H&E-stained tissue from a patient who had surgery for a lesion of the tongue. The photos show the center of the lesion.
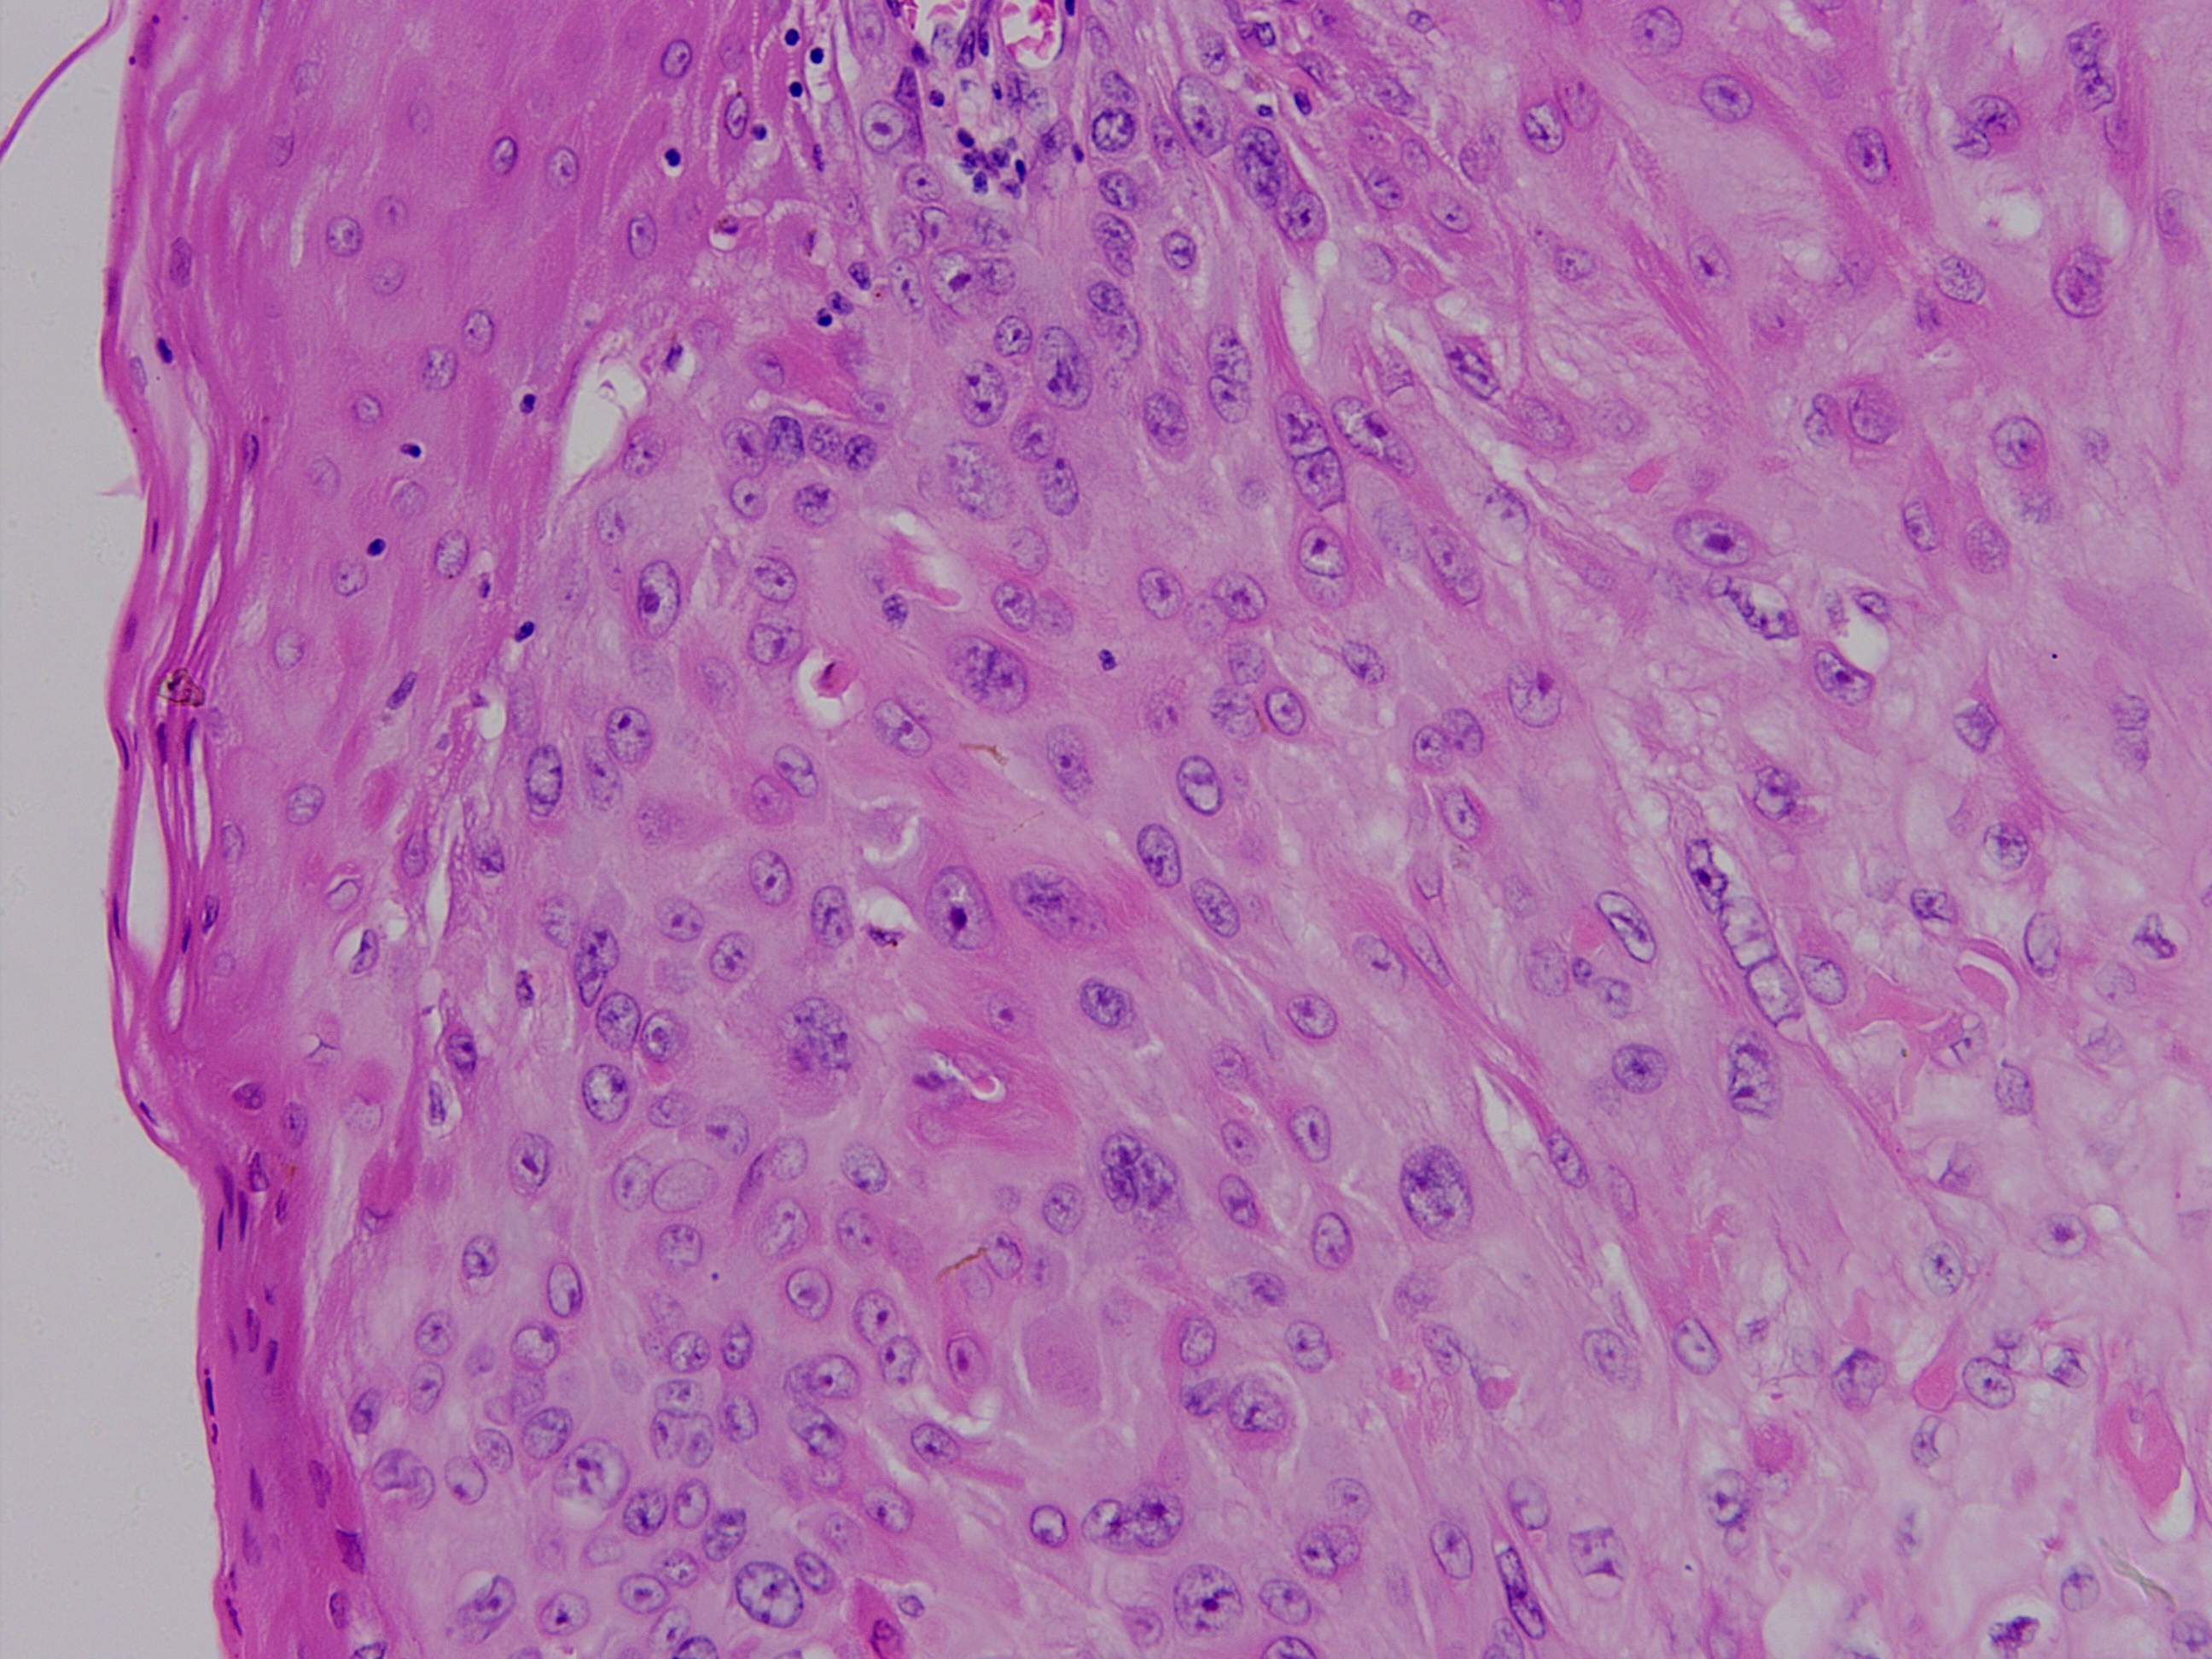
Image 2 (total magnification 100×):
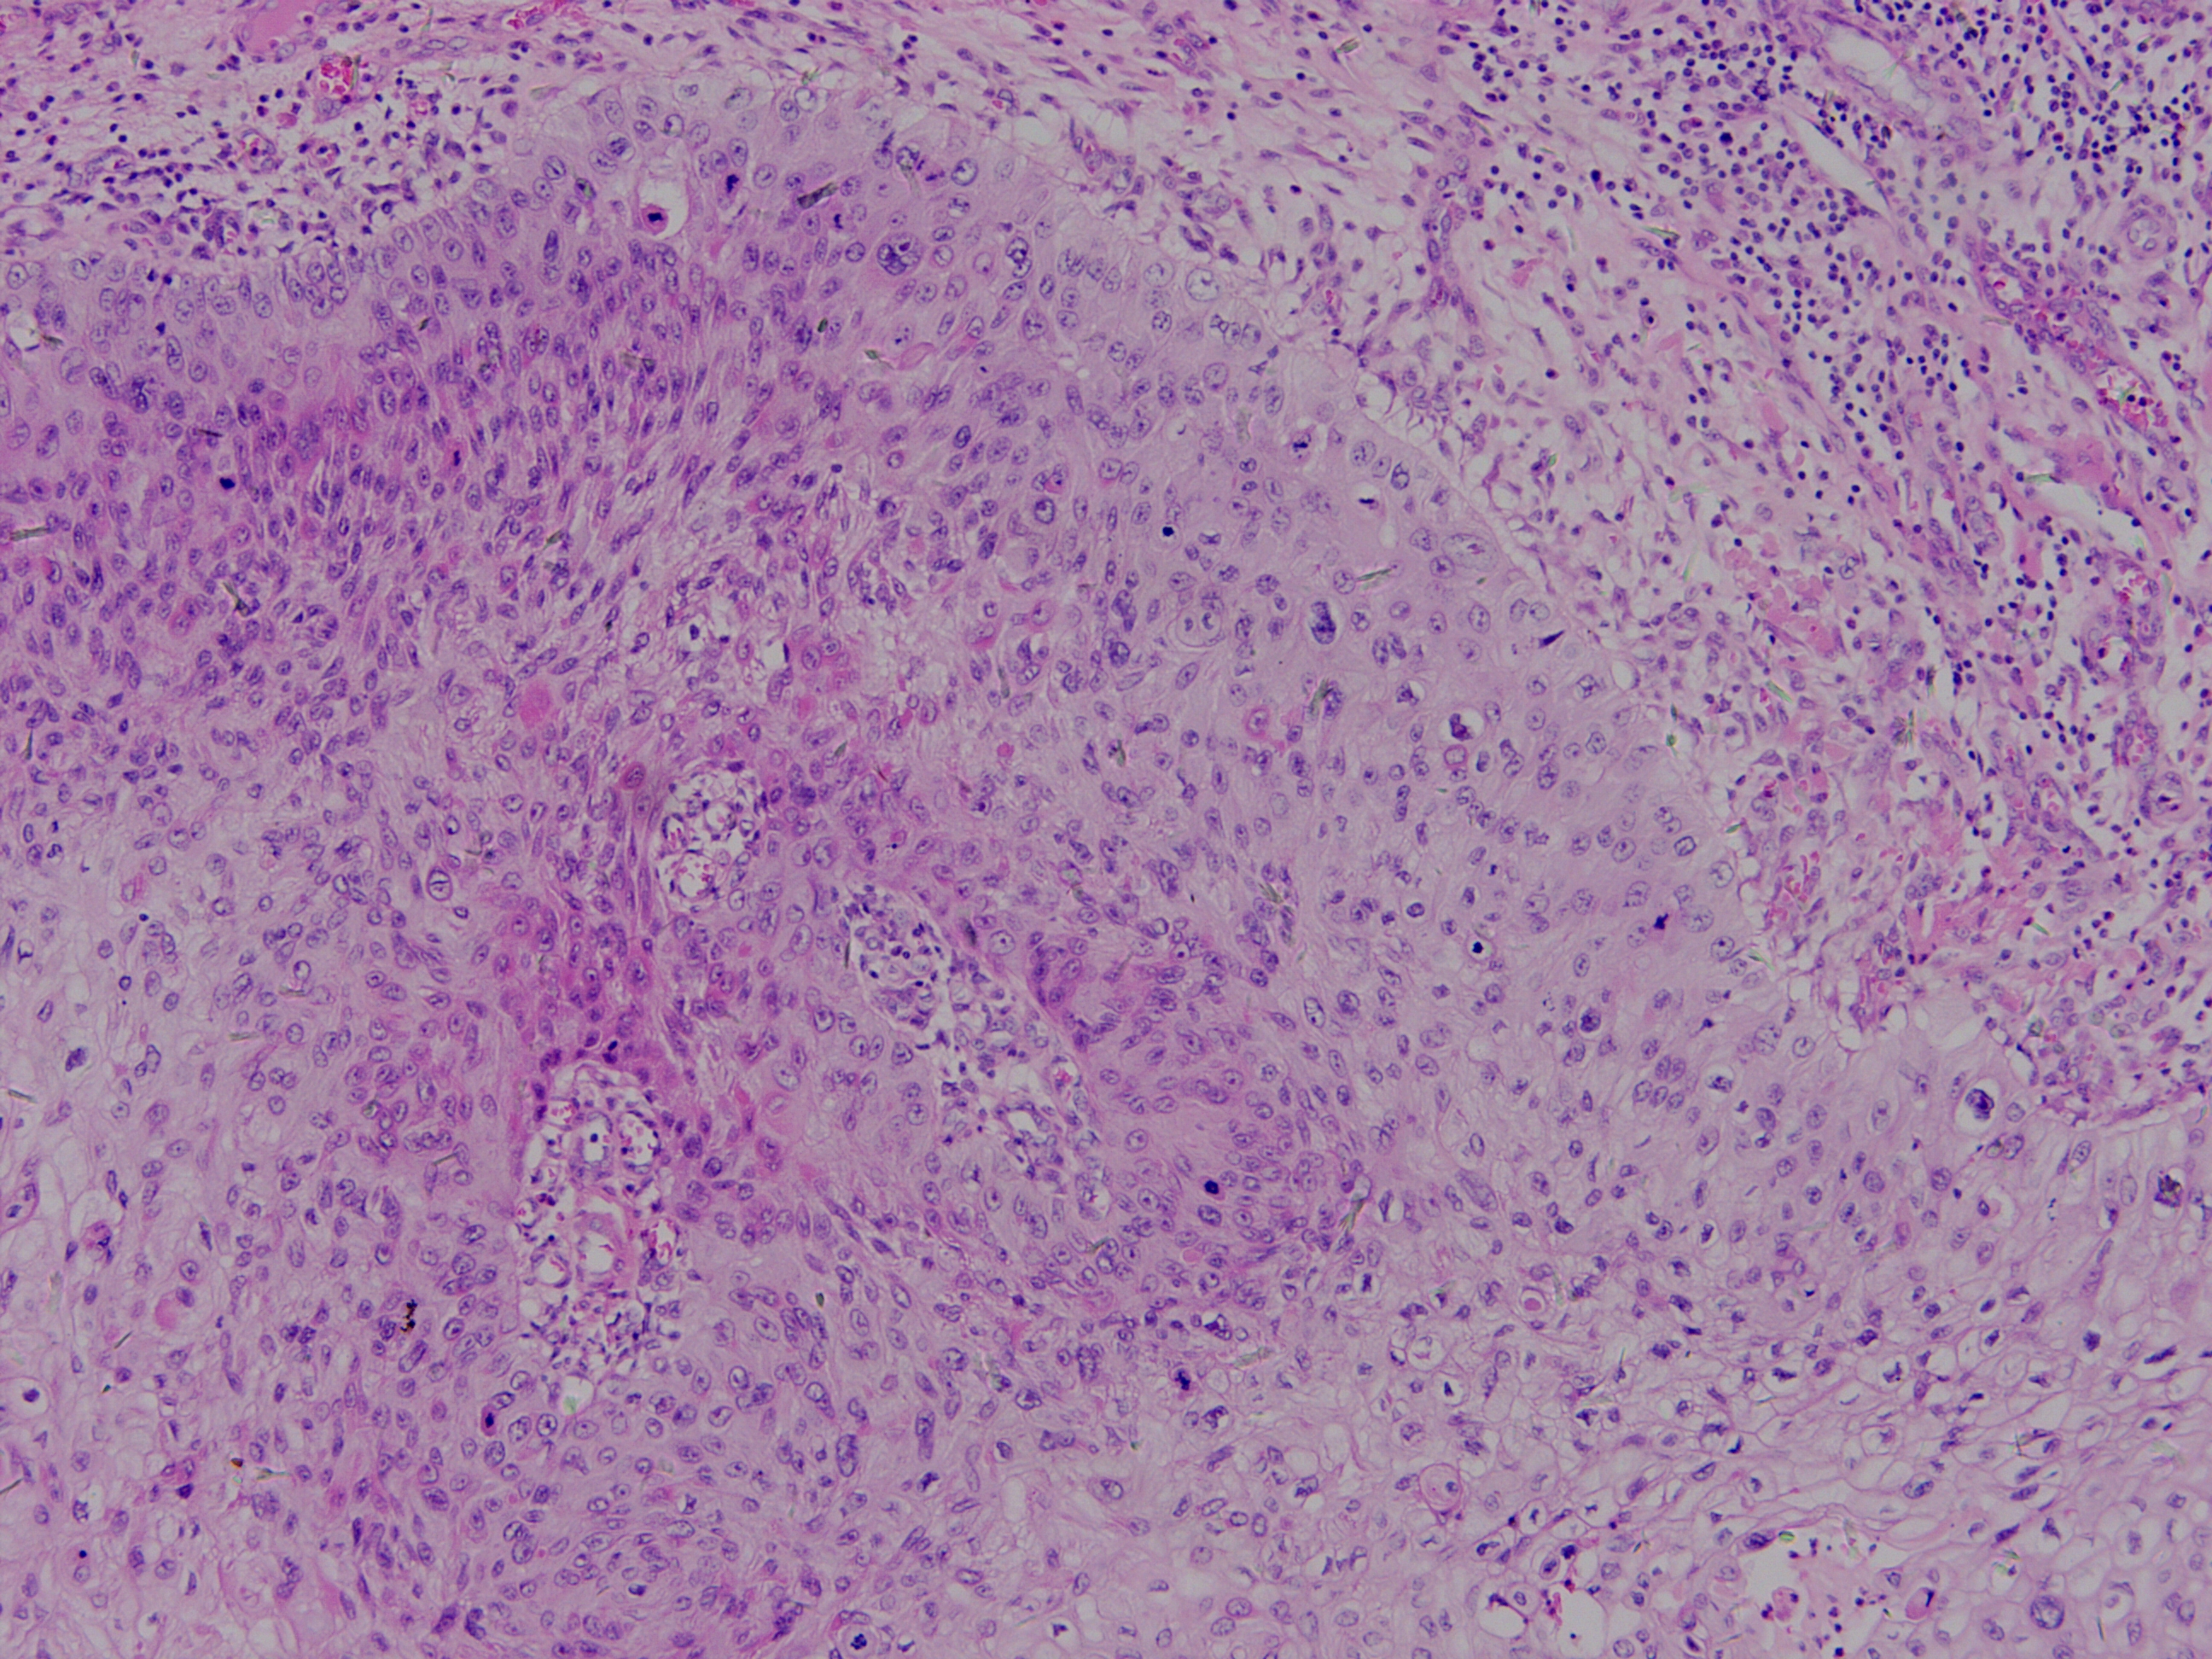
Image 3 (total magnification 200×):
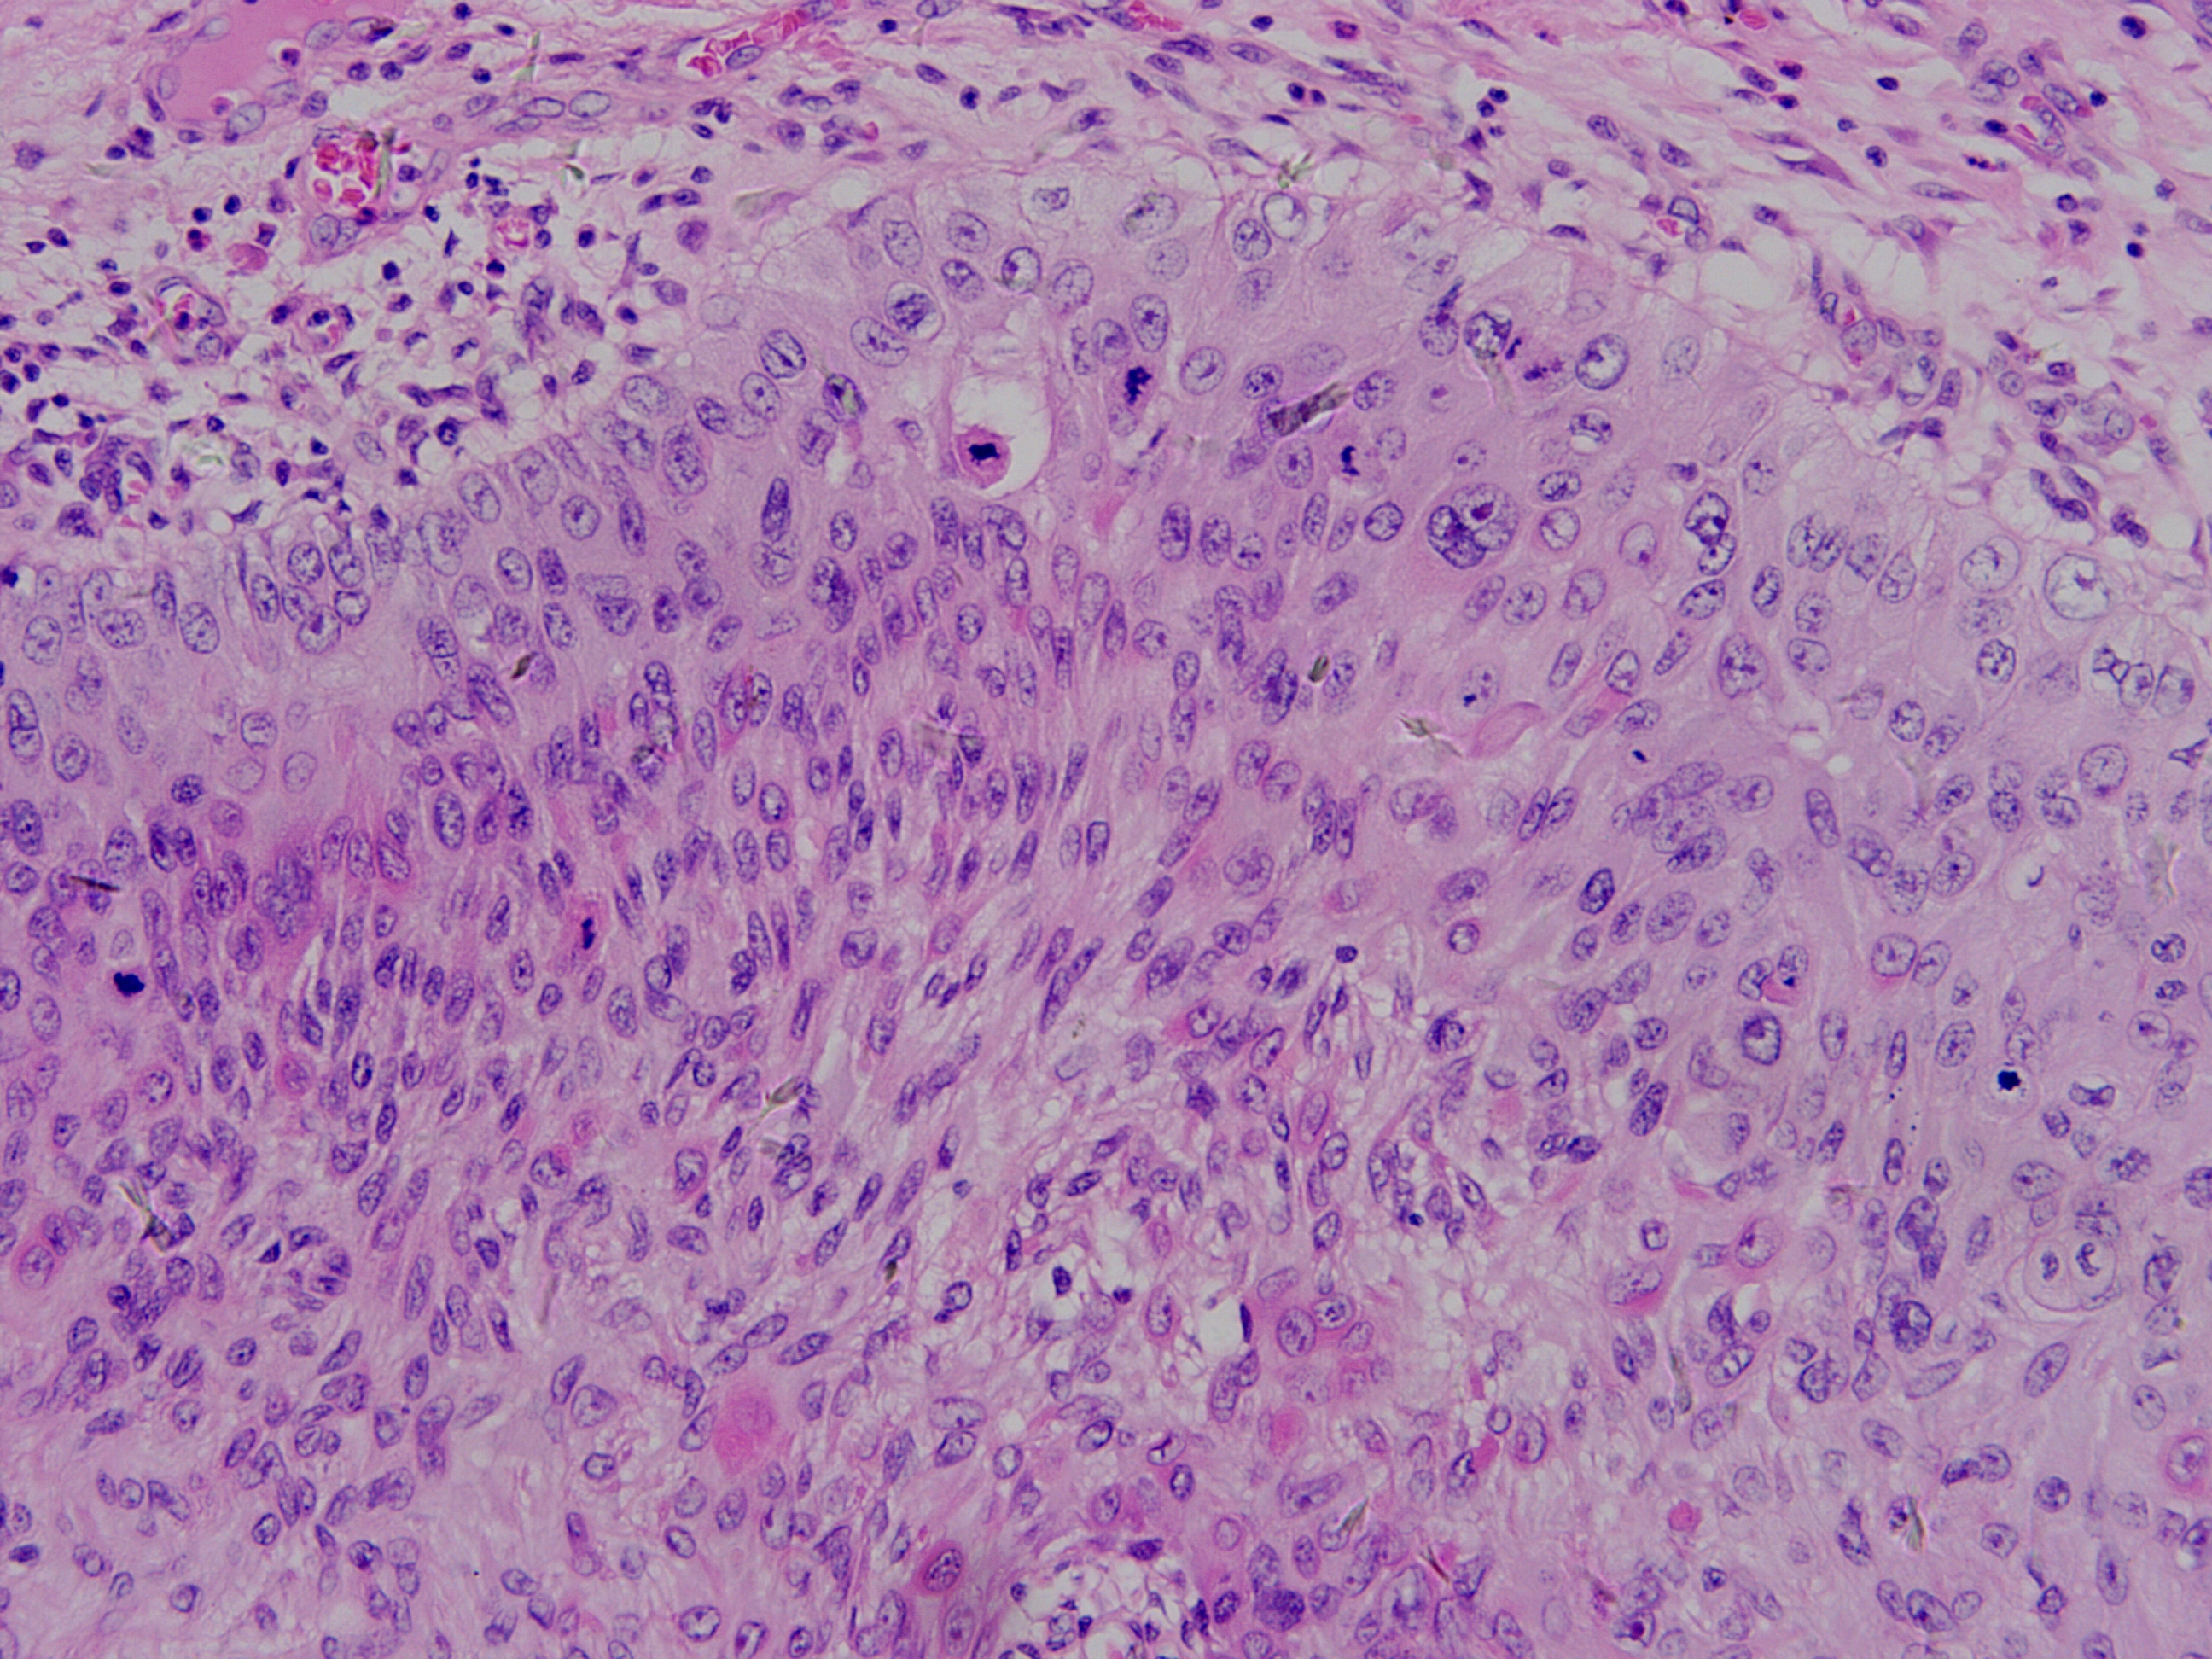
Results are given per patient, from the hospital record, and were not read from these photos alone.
The patient's tumor was reported as squamous cell carcinoma (SCC), well differentiated. The record does not list vascular invasion, perineural invasion (PNI) or lymph node metastasis. The resection margin was recorded as clear of tumor.